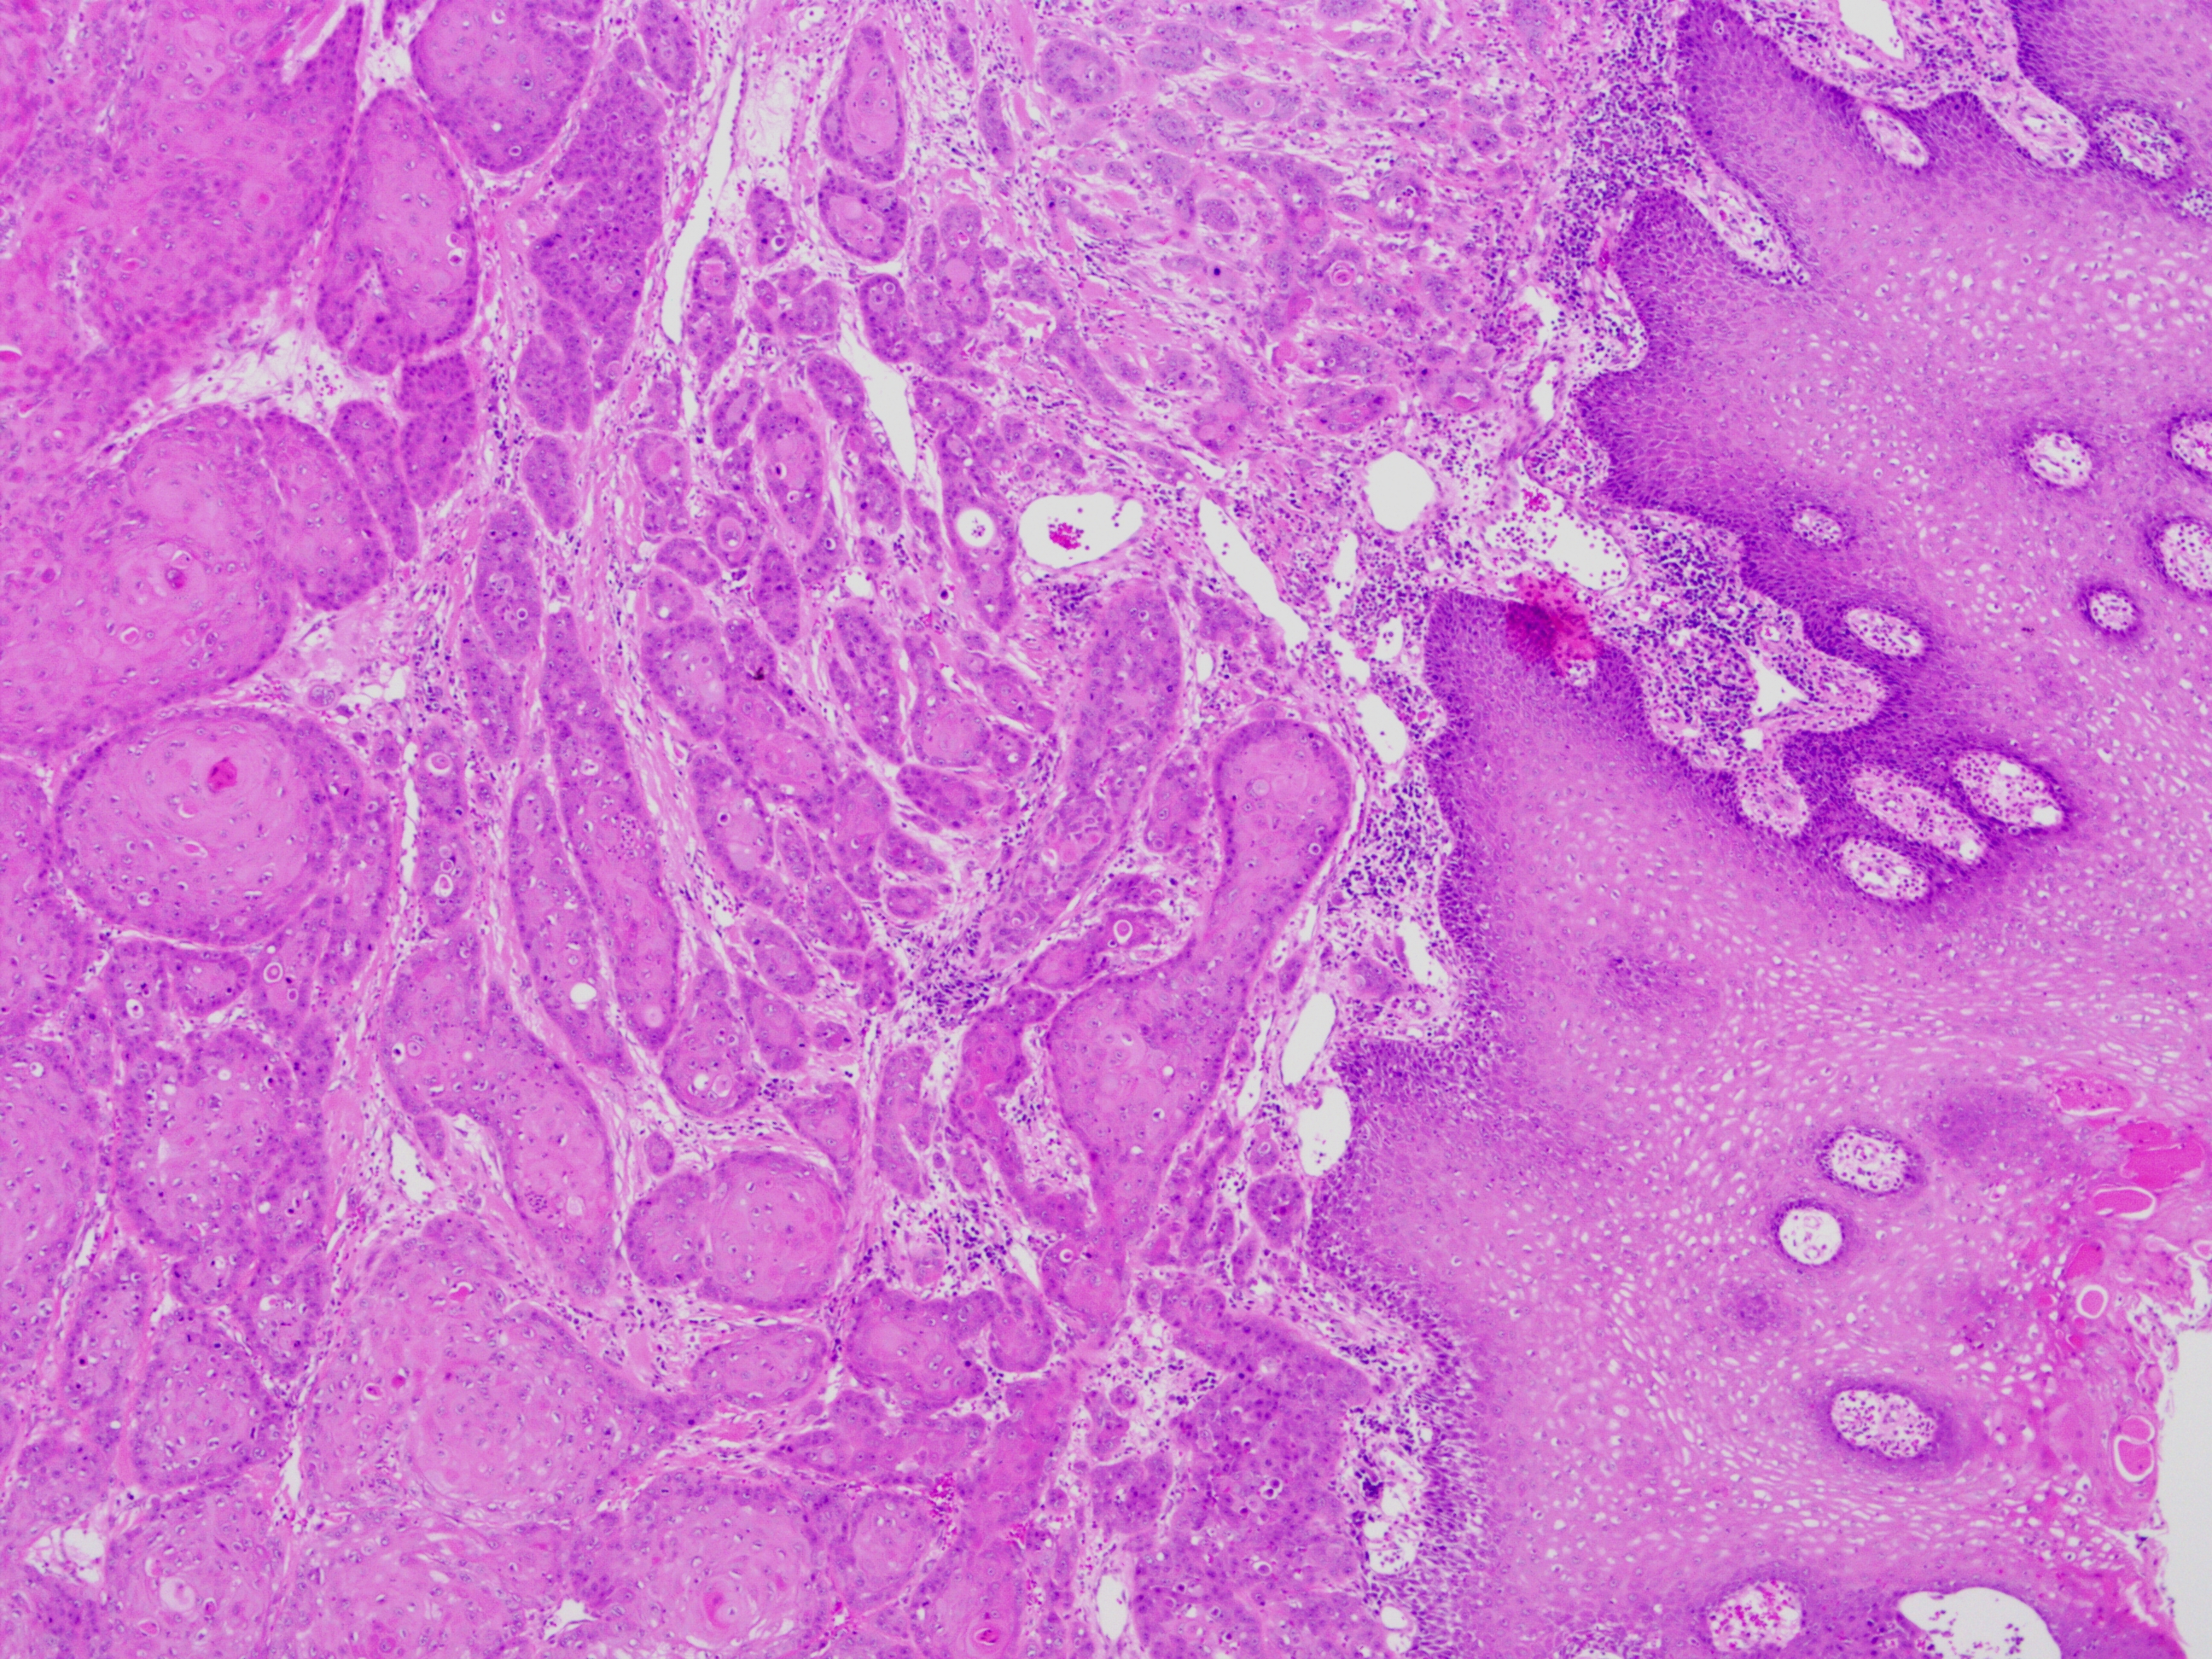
(H&E, 4x objective)
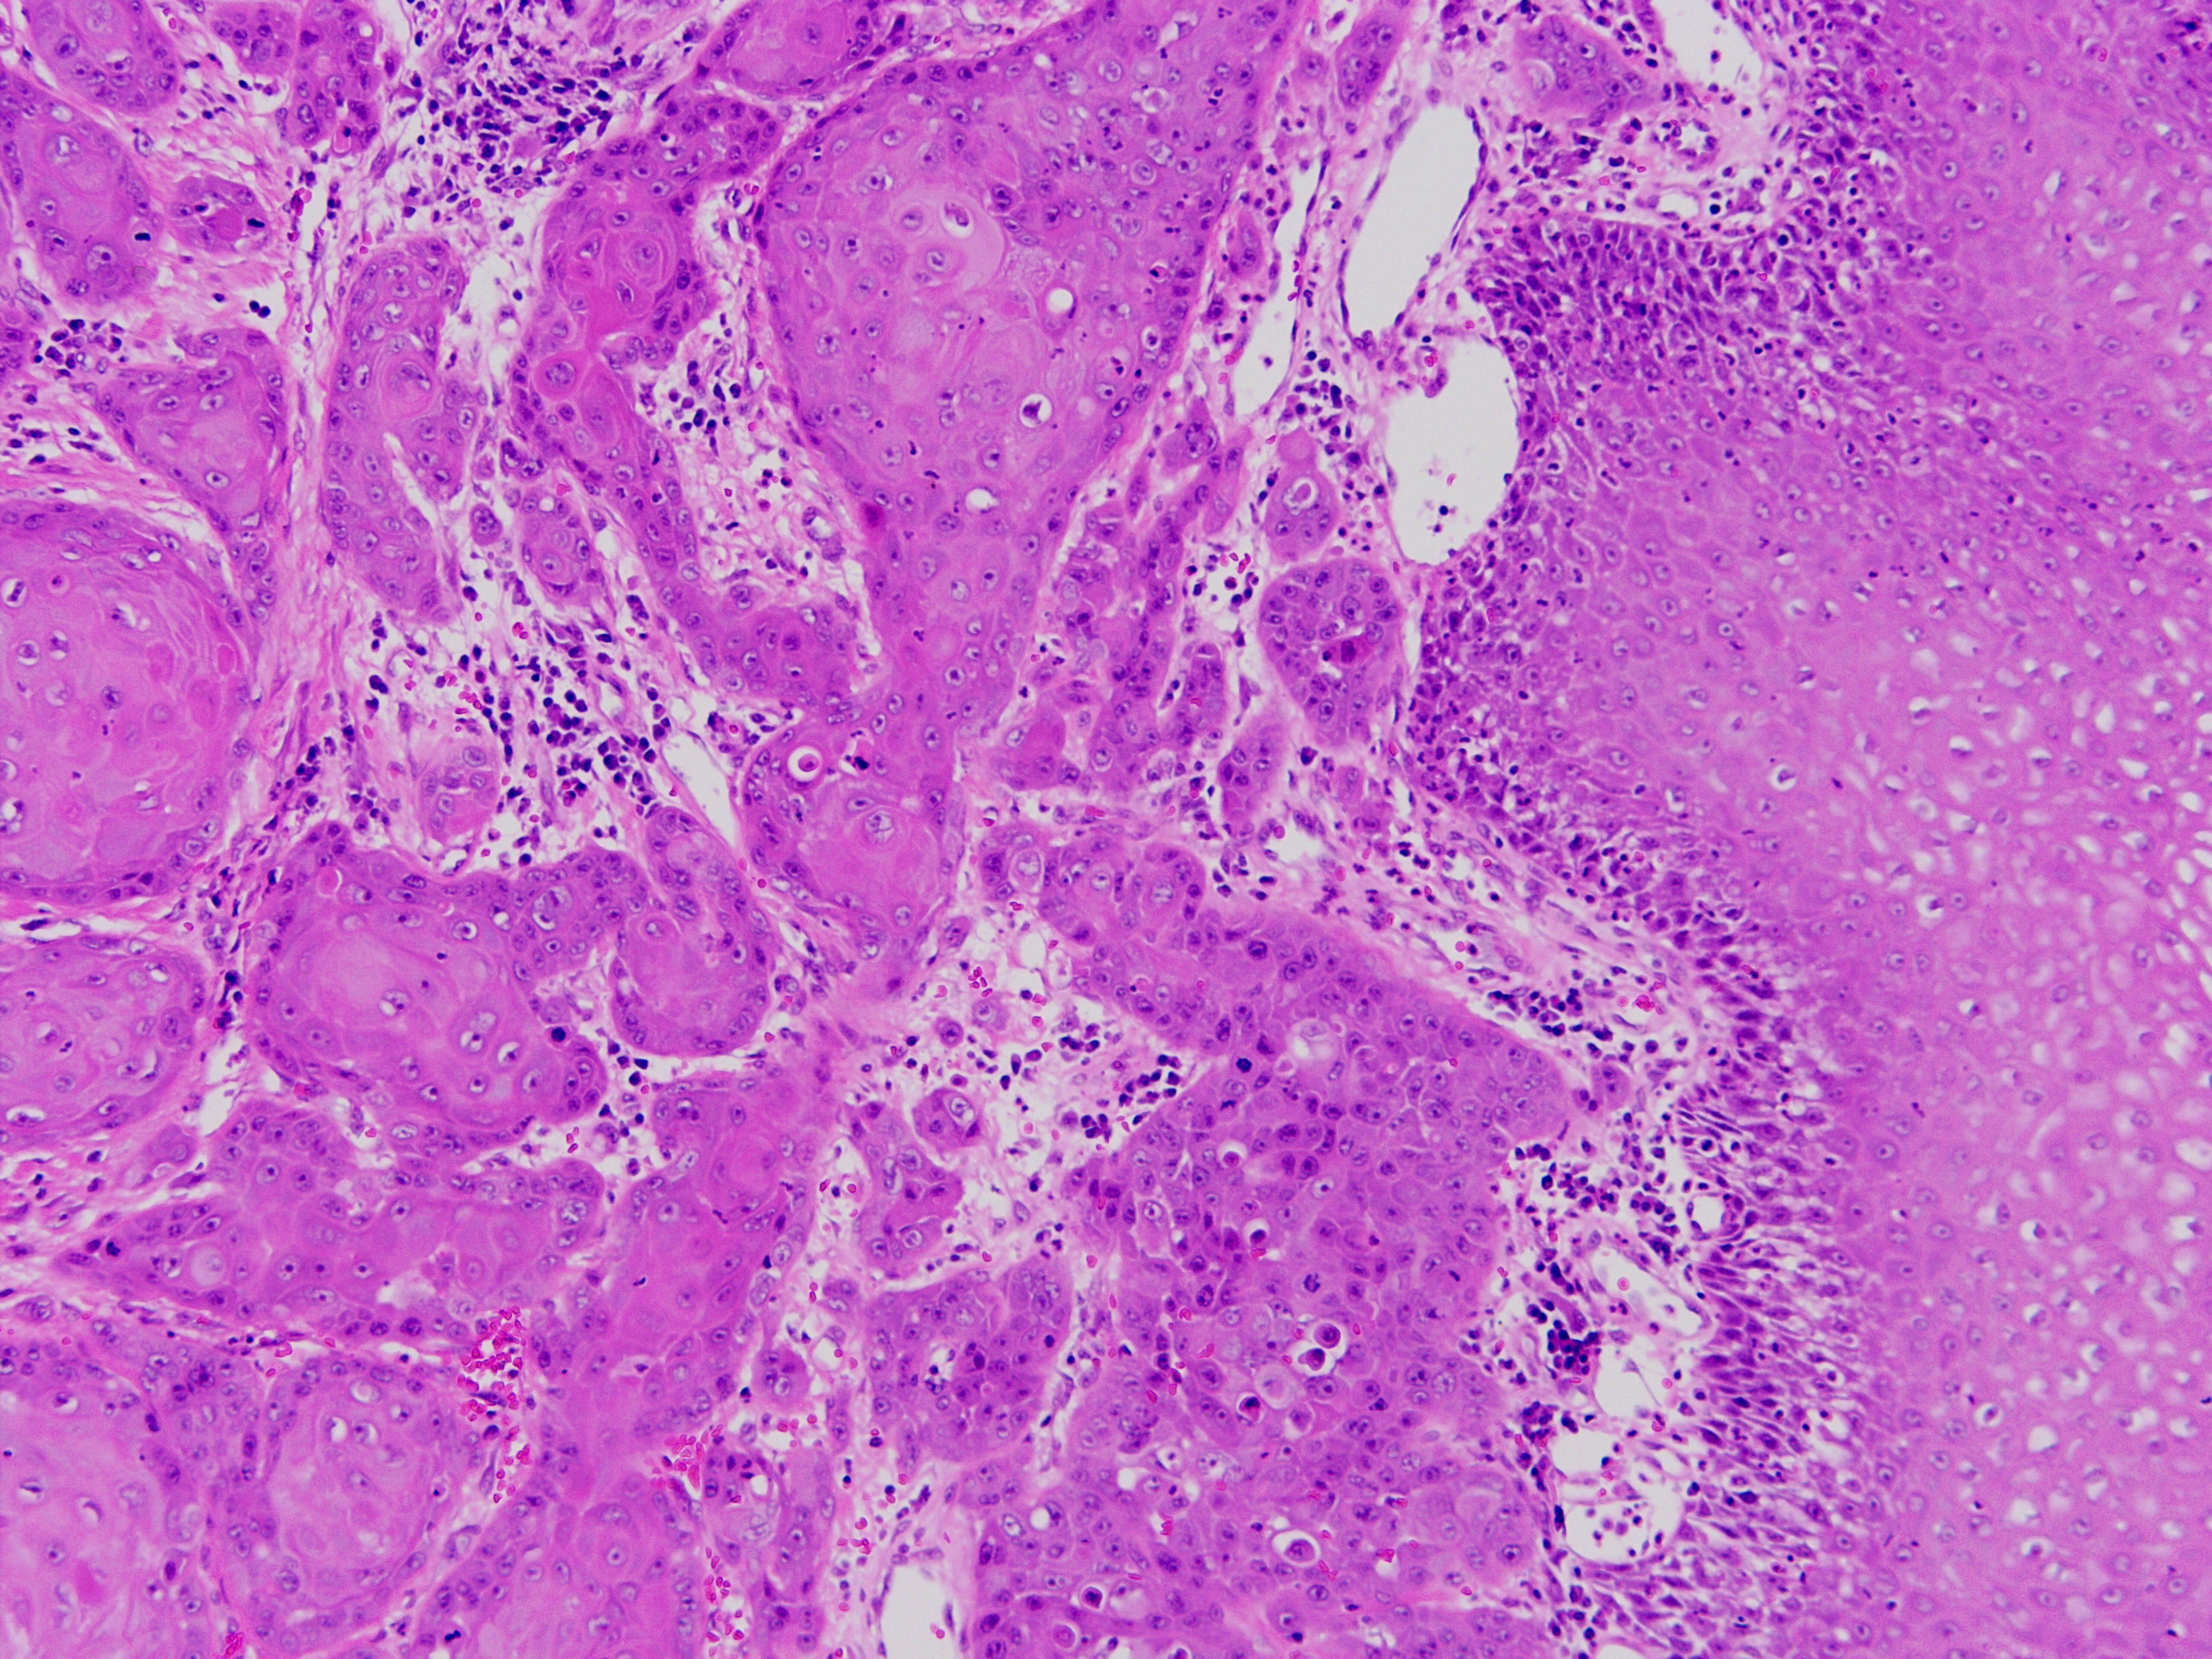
(H&E, 10x objective)
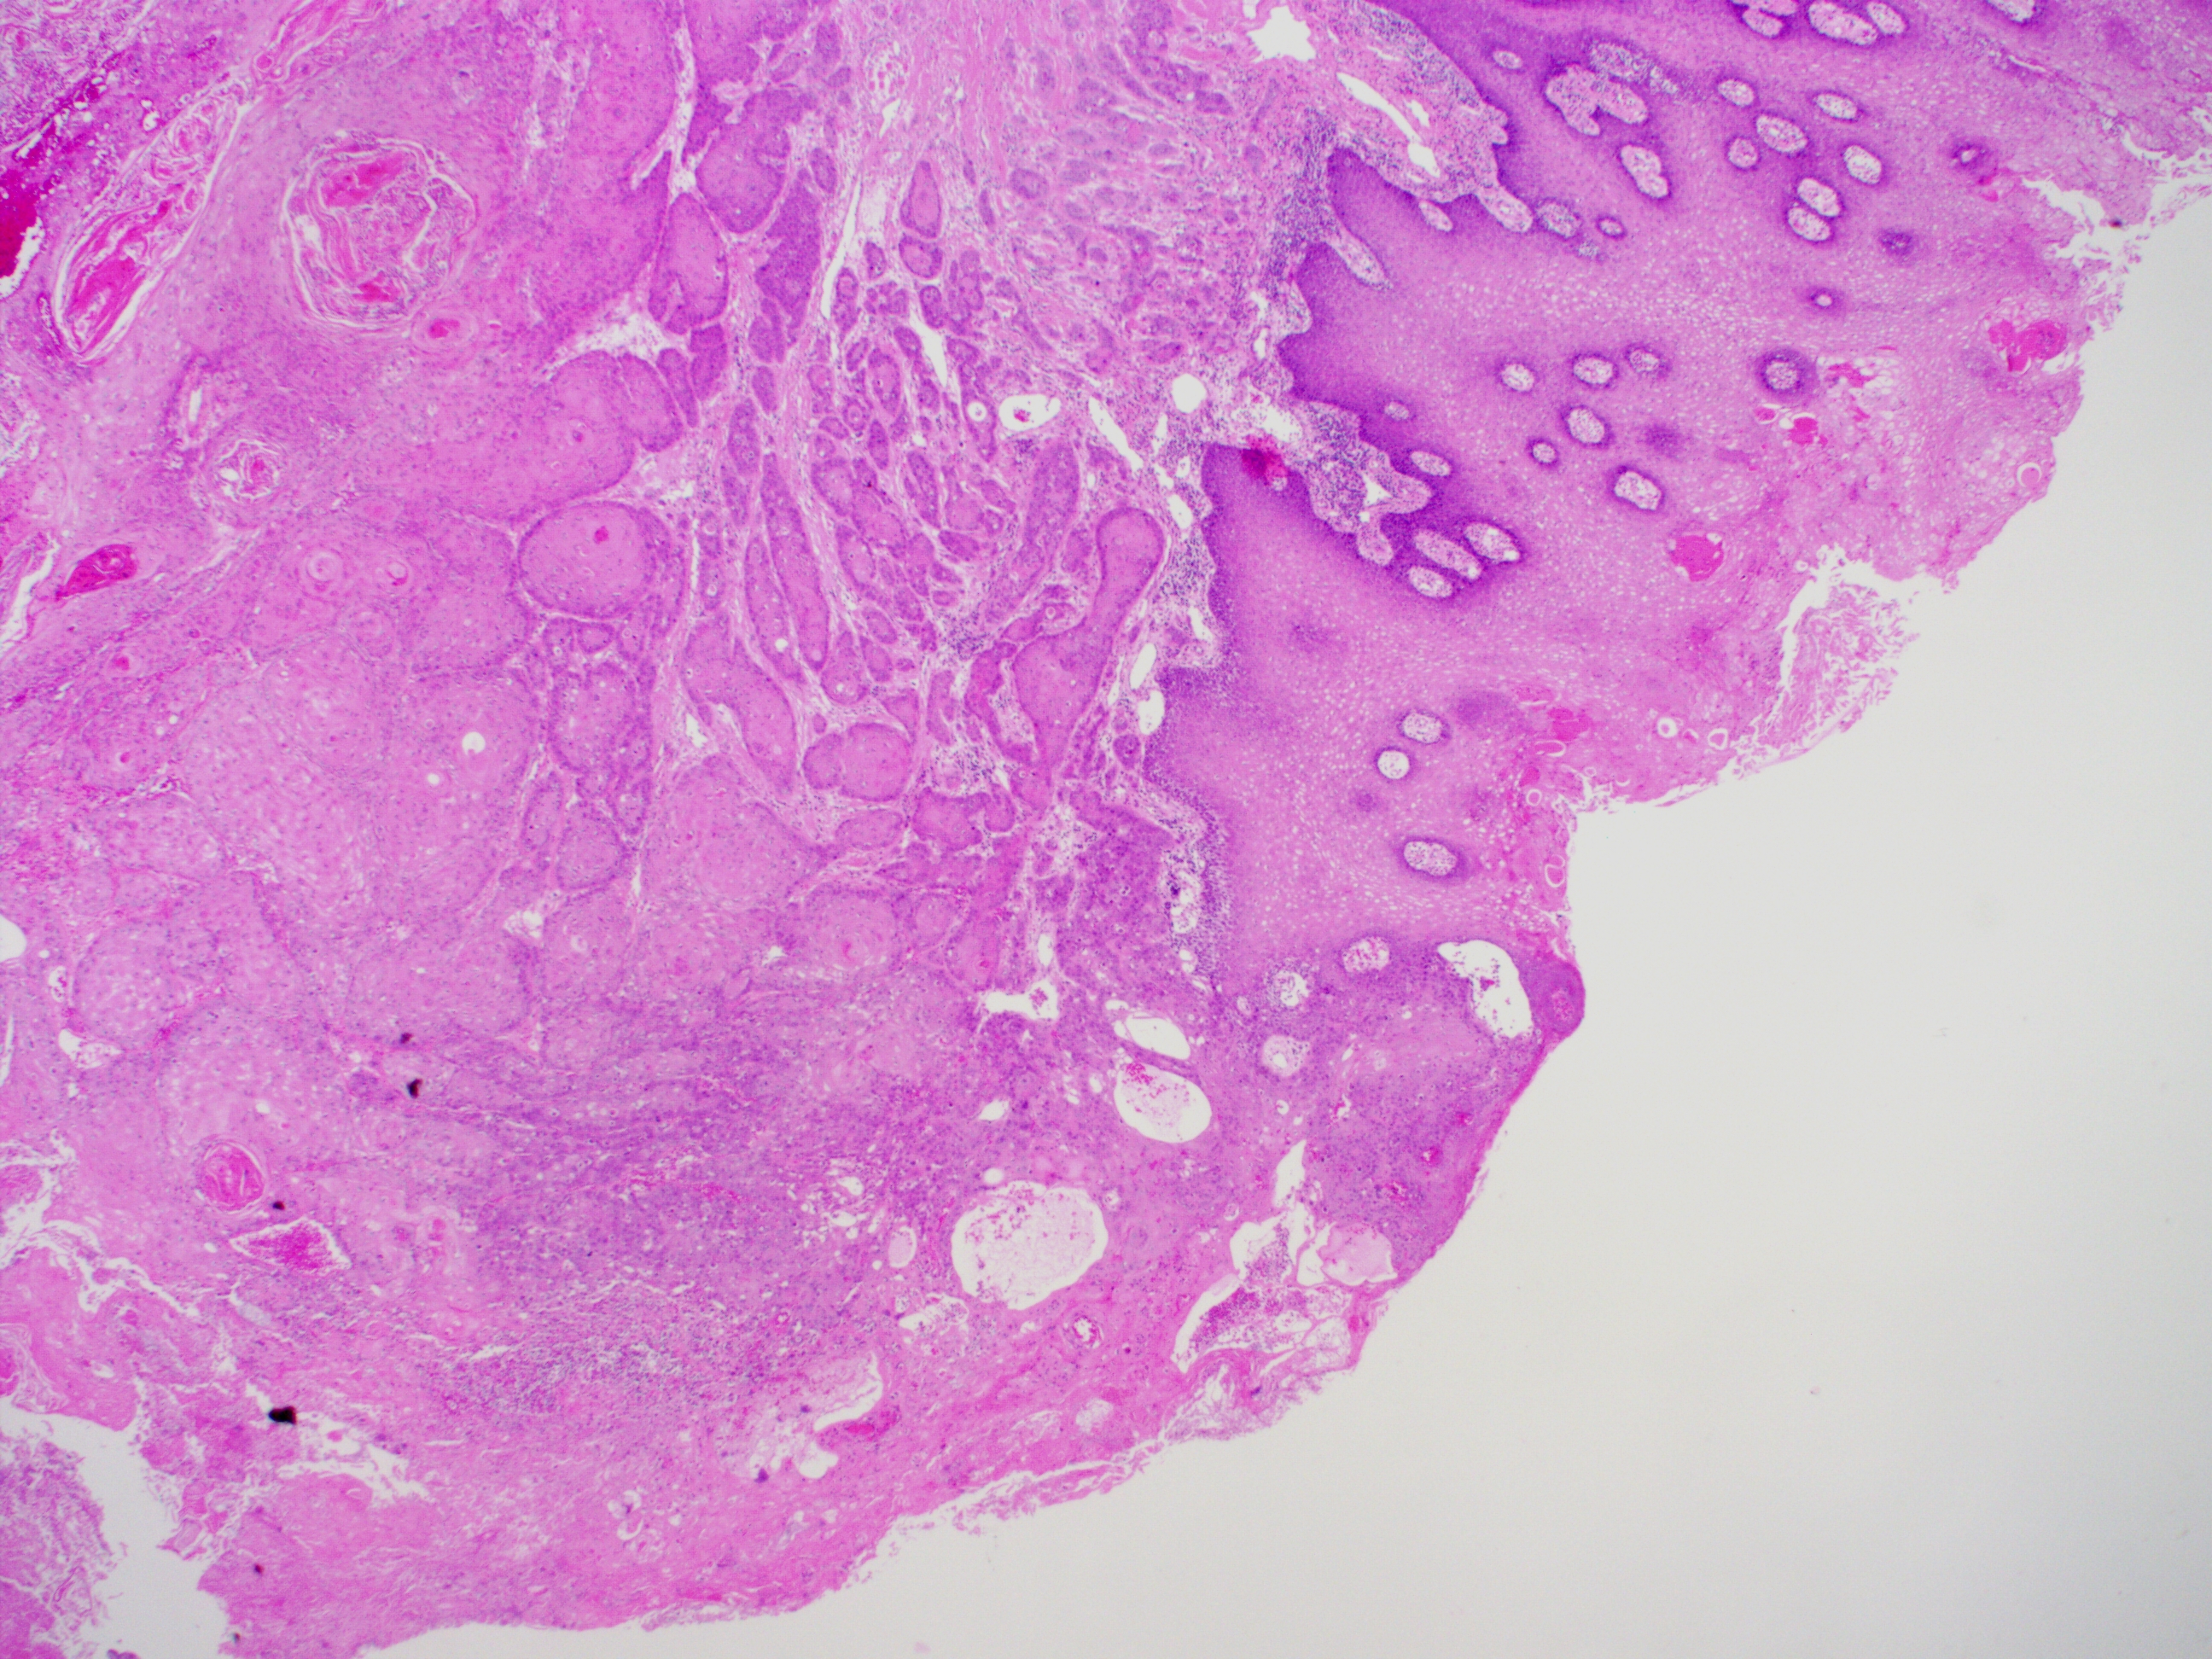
(H&E, 2x objective)
H&E-stained tissue from a patient who had surgery for a lesion of the tongue. The photos show the lesion.
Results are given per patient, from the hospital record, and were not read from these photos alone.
The diagnosis is well differentiated oral squamous cell carcinoma. The record also documents perineural invasion. There is no record of vascular invasion or regional lymph node metastasis. The resection margin was recorded as negative.